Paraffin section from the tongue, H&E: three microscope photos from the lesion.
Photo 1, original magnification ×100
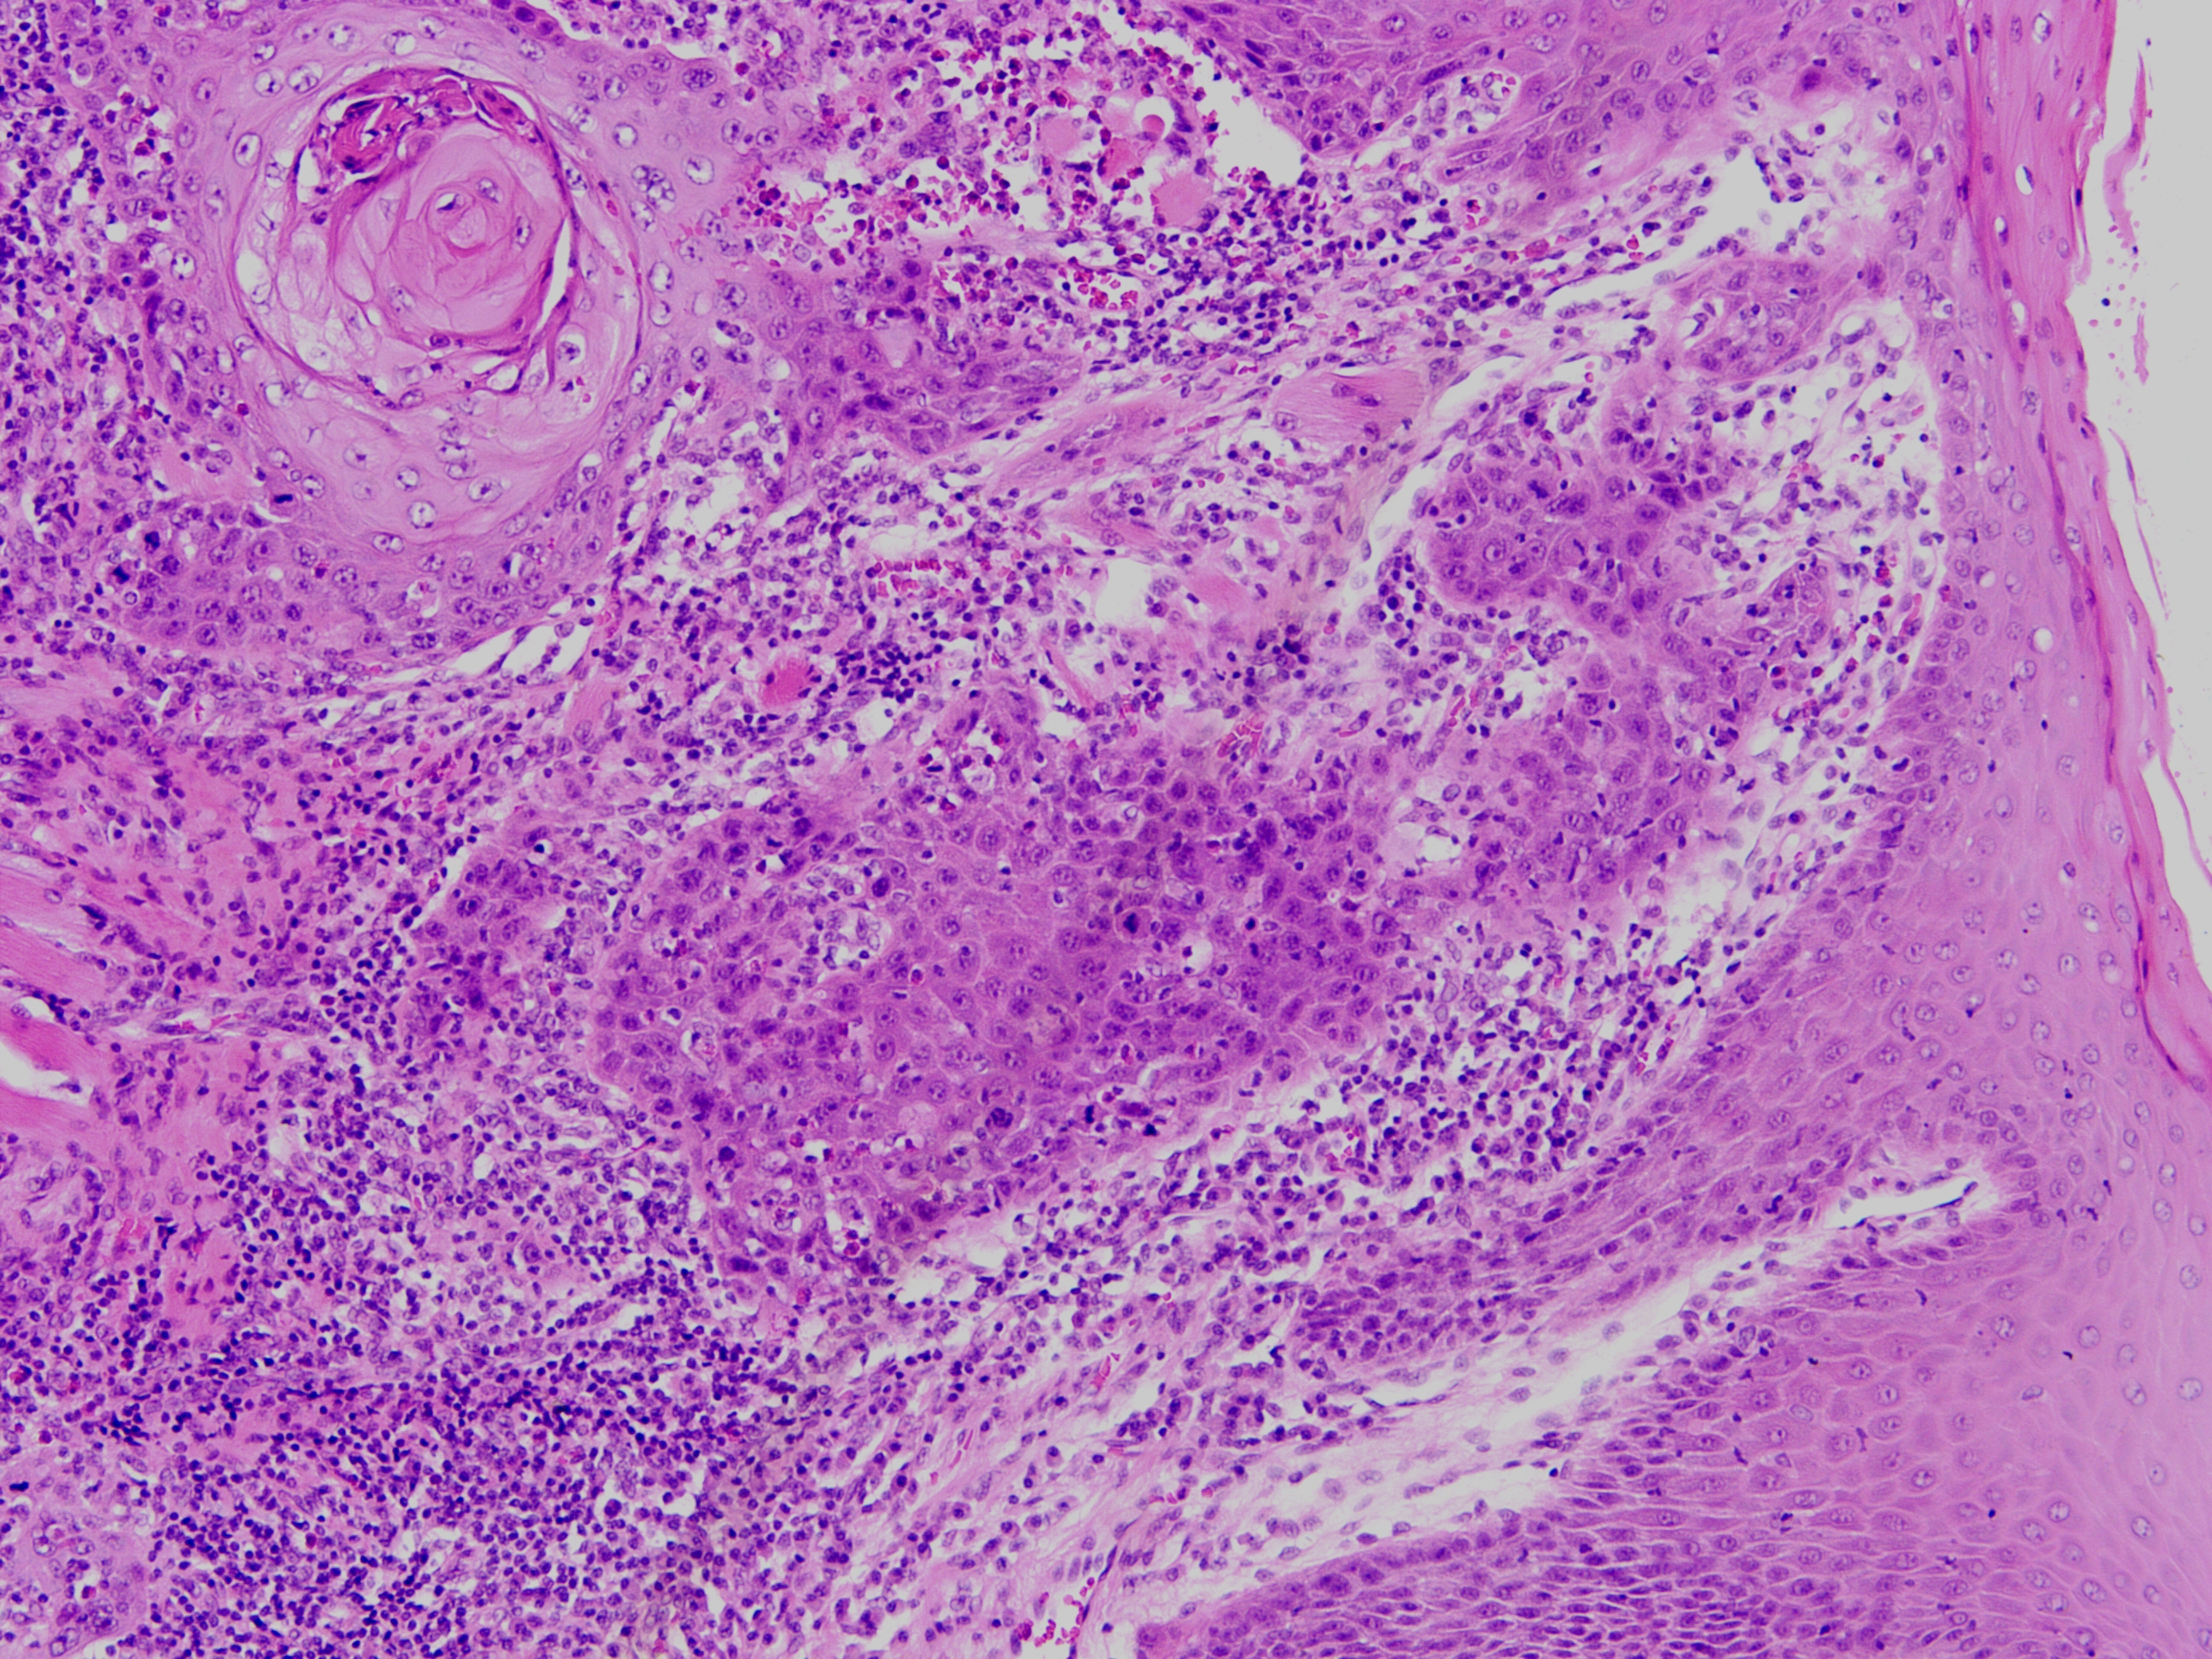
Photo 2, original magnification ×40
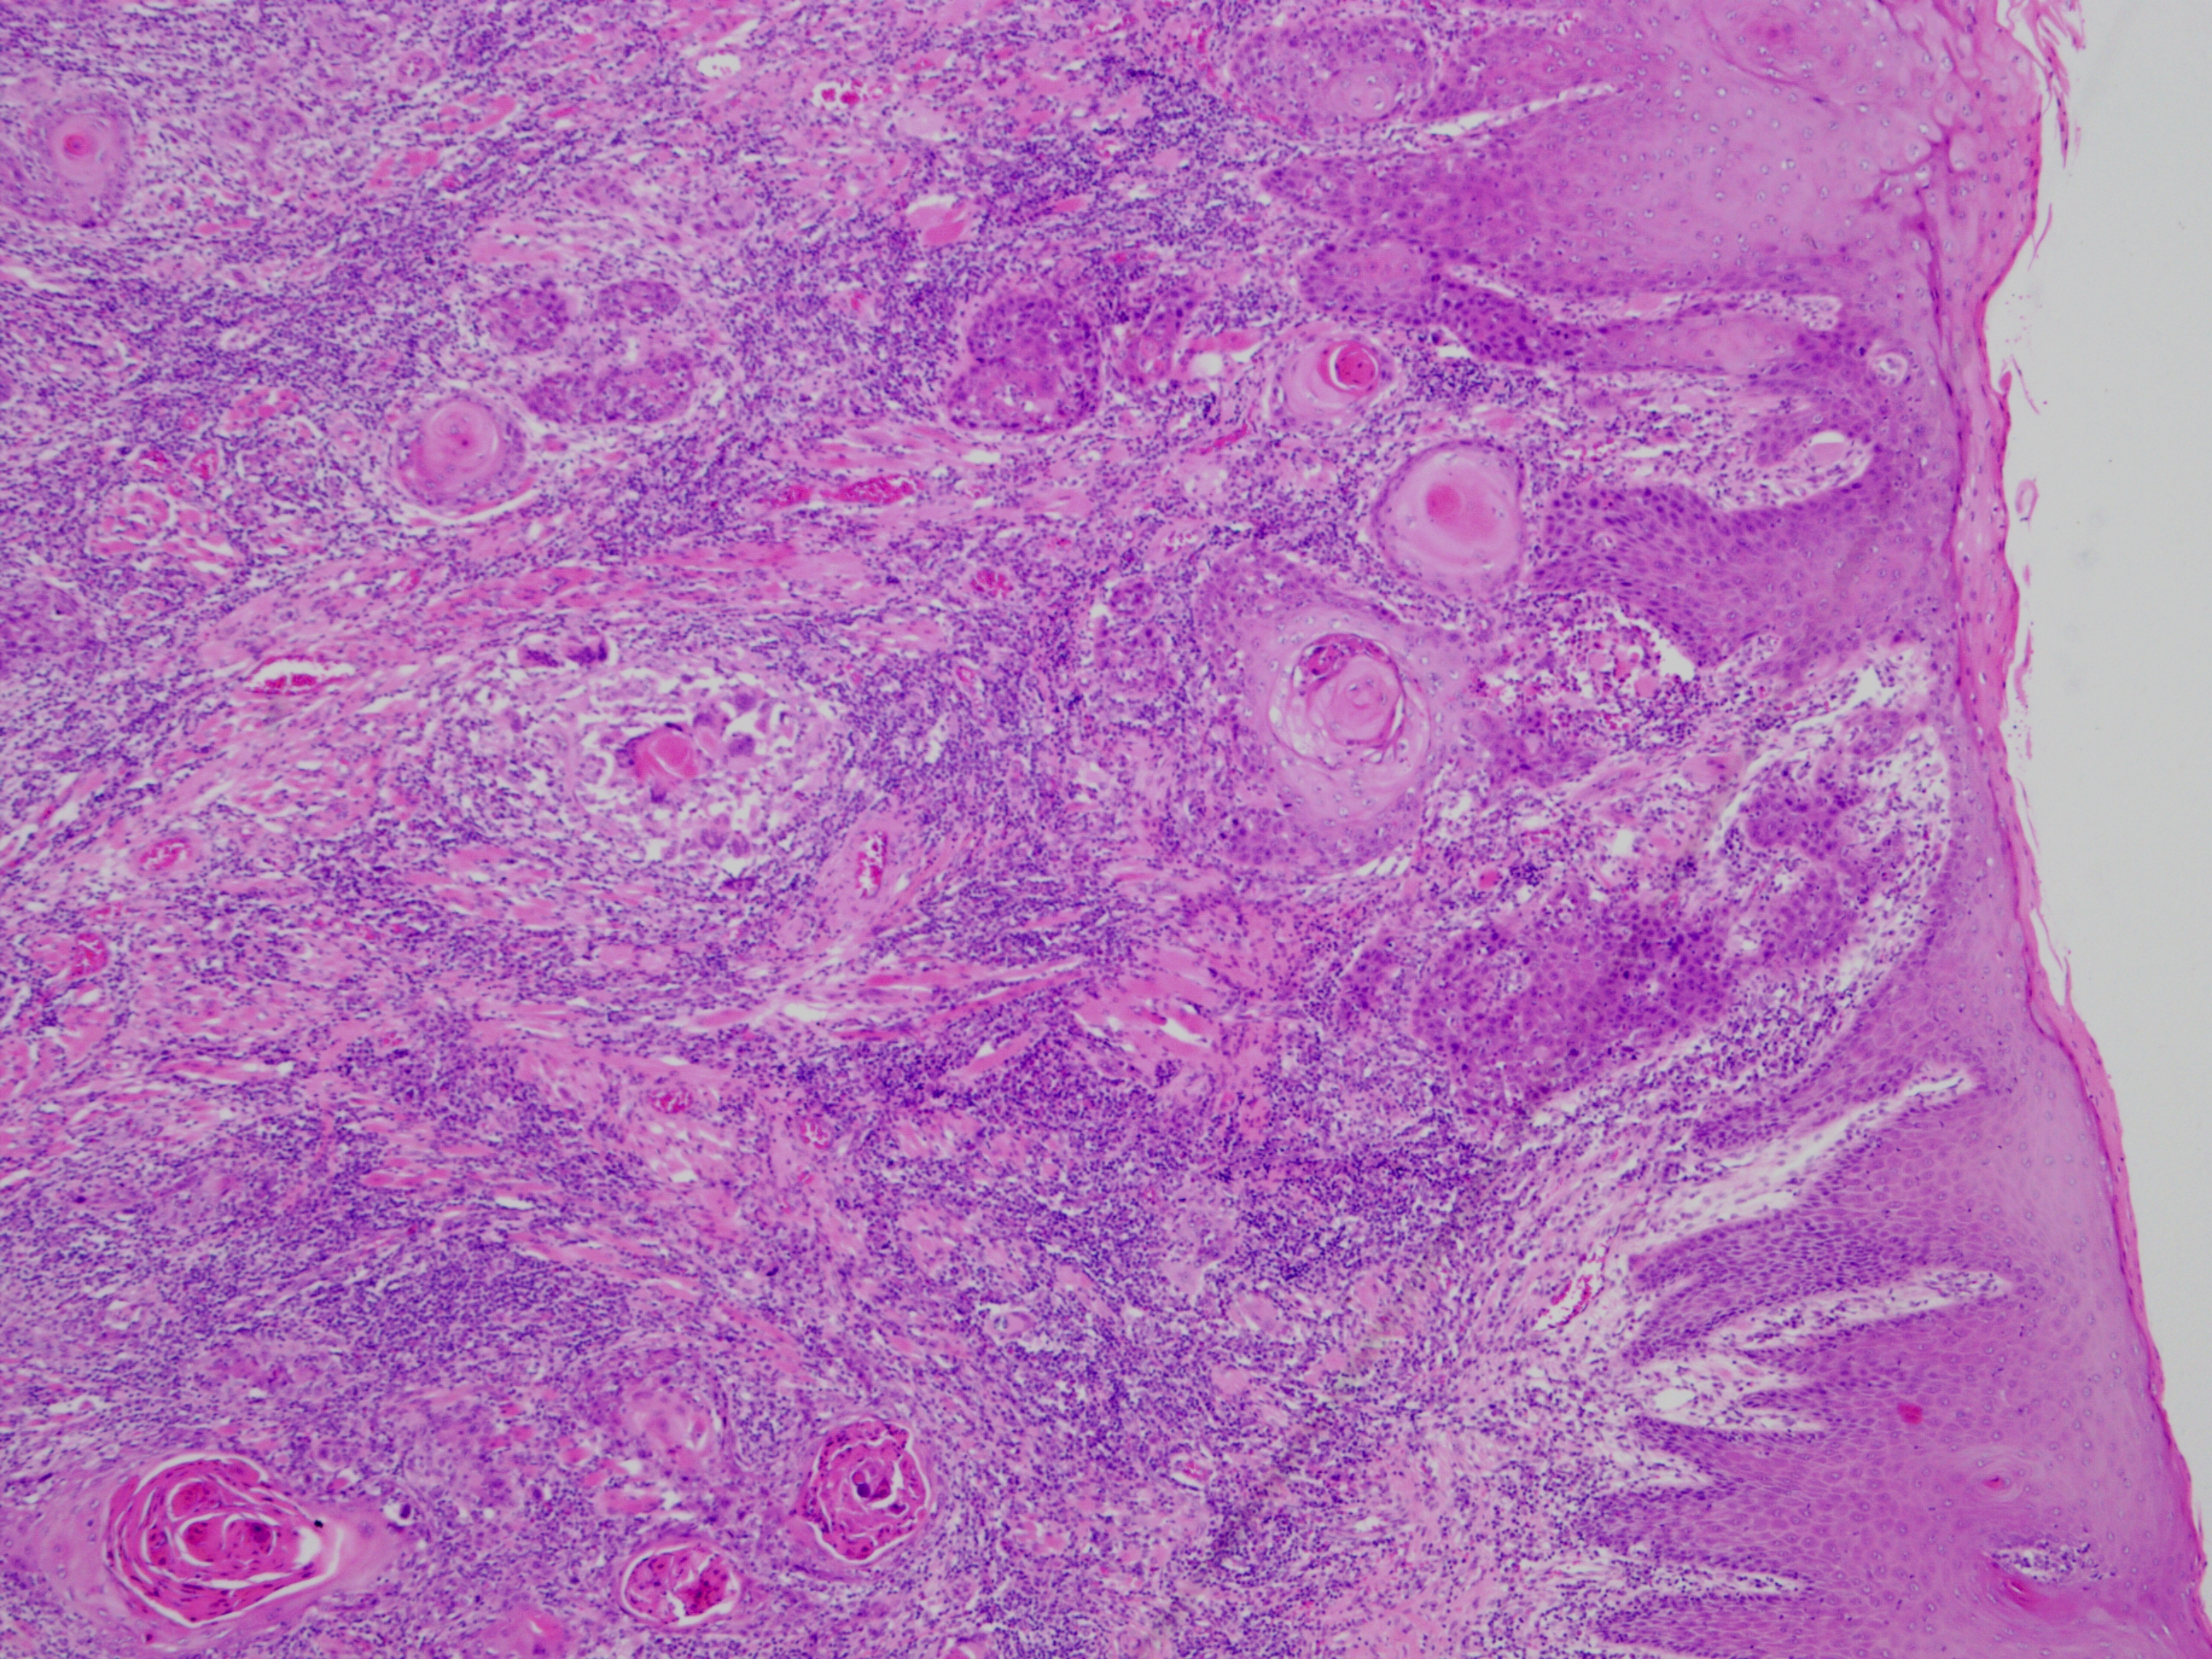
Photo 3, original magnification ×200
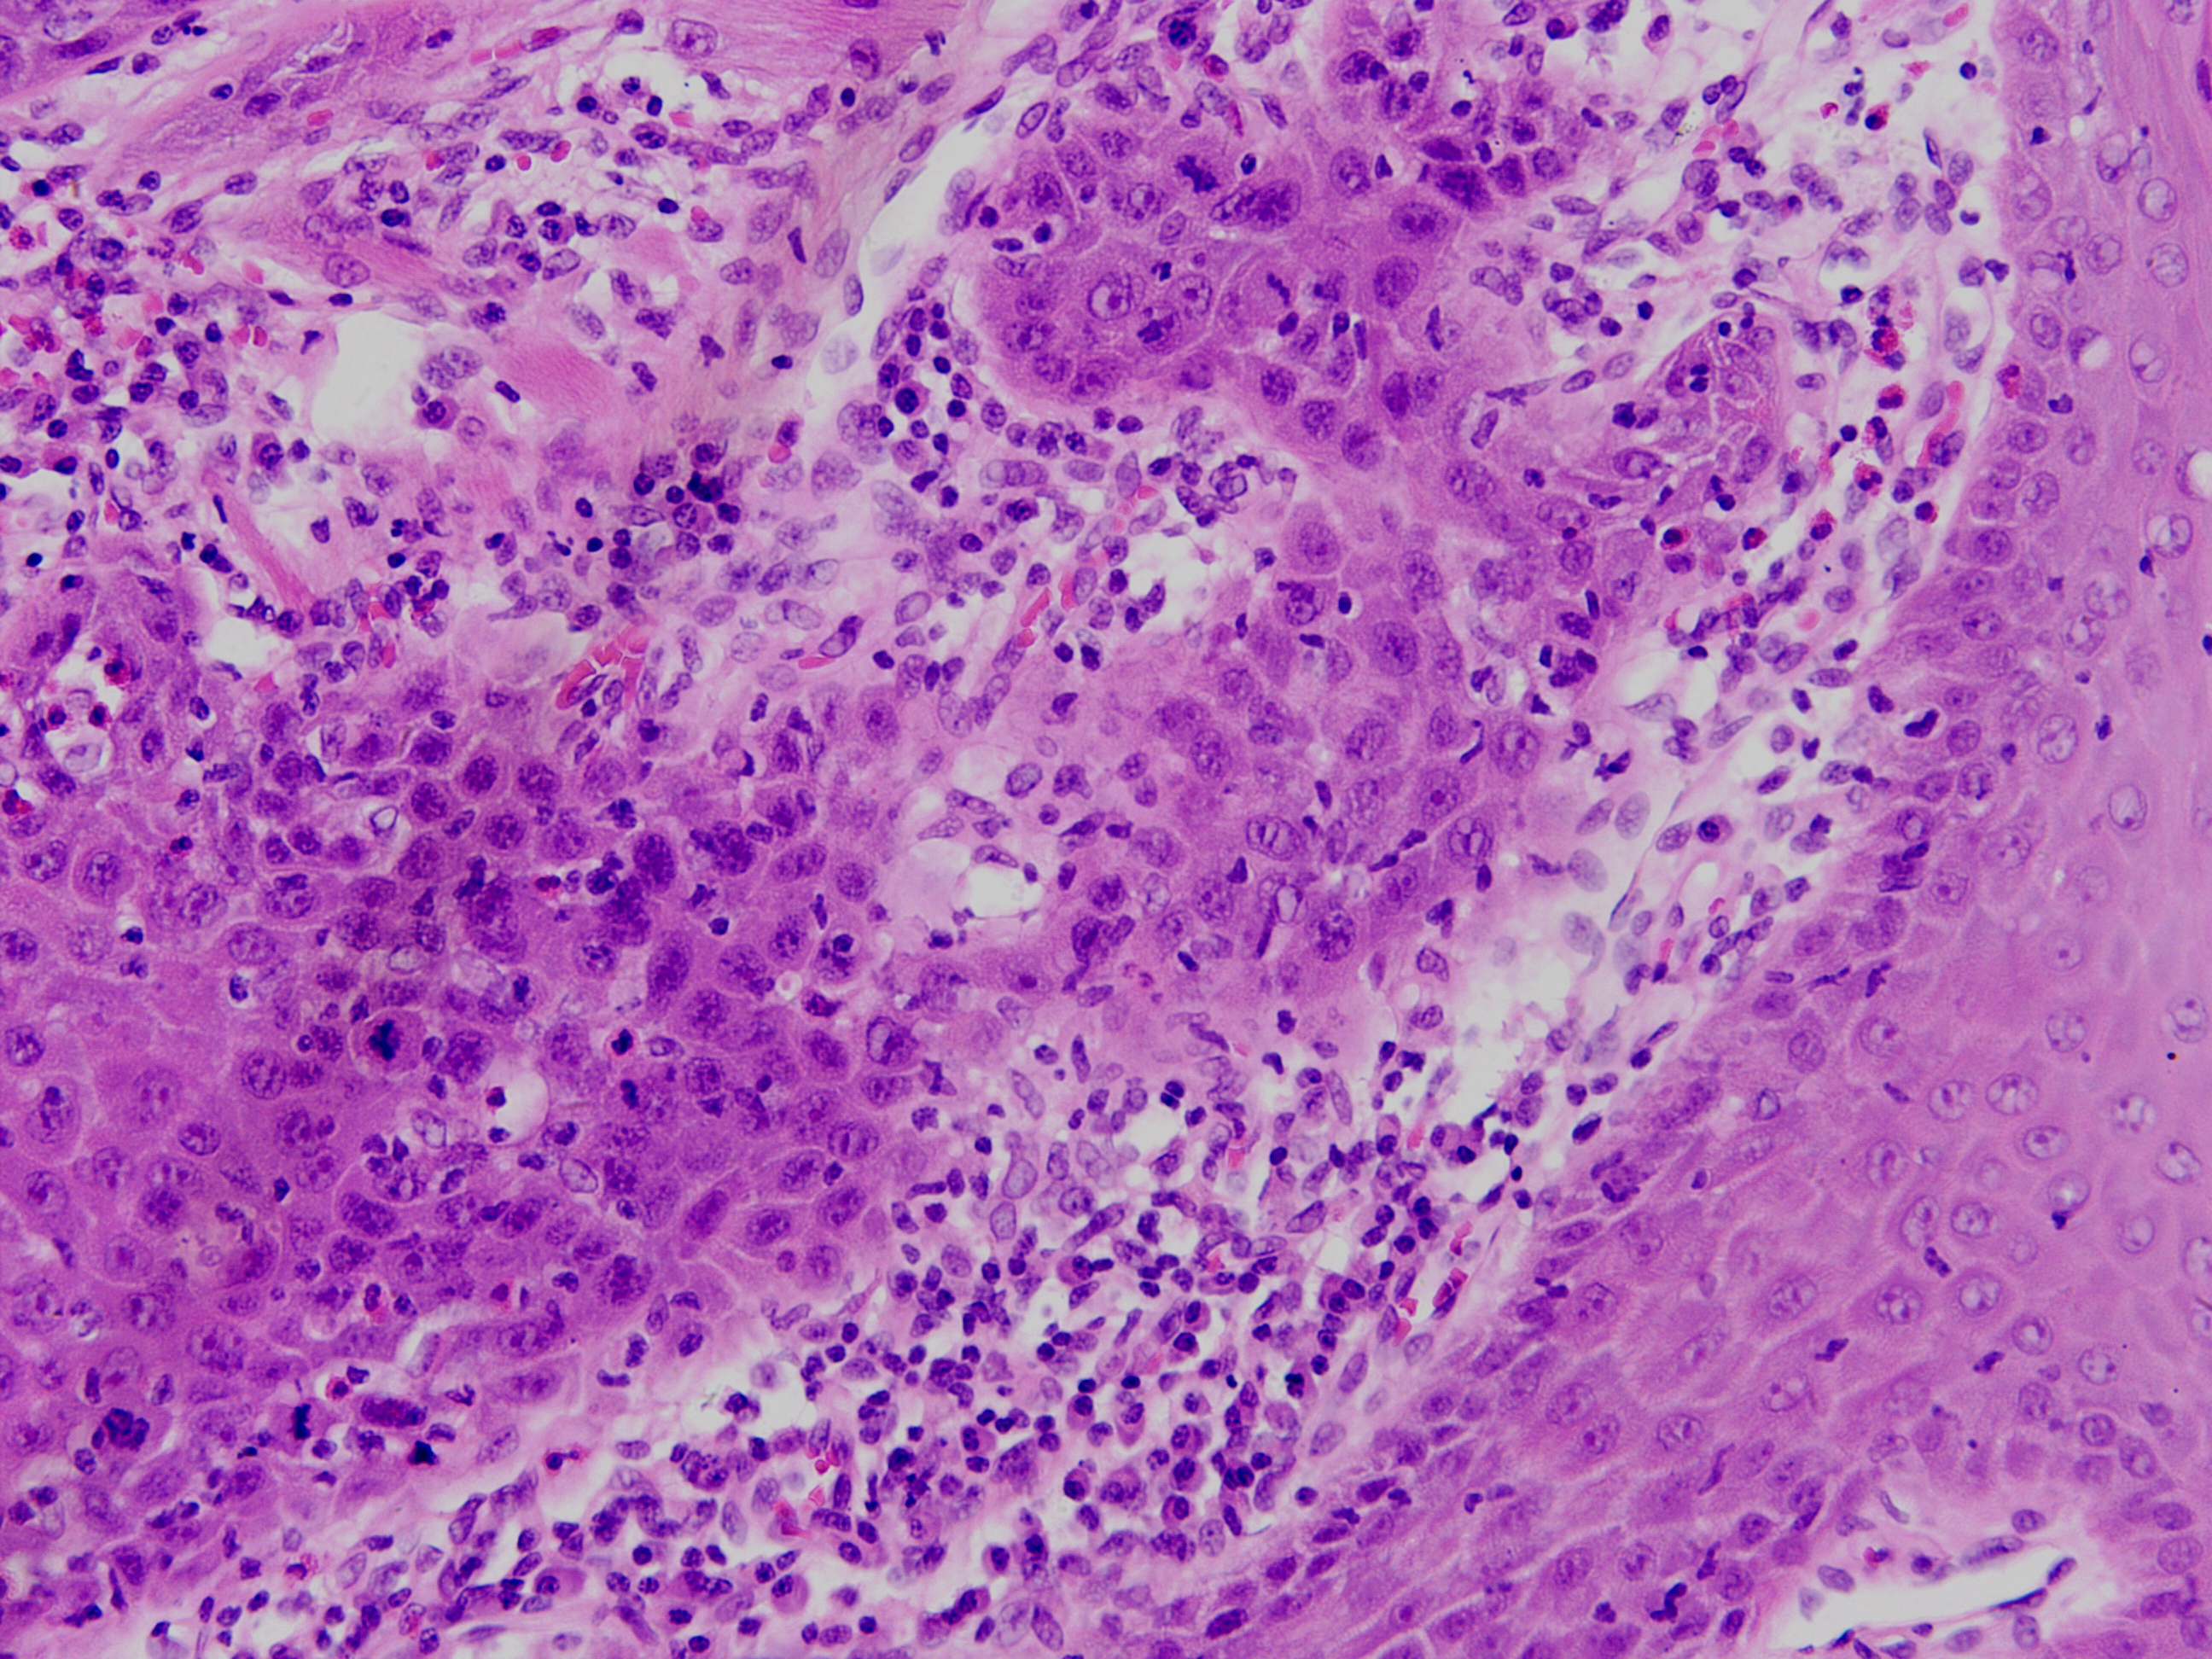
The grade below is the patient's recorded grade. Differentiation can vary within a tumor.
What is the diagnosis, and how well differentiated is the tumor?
Moderately differentiated squamous cell carcinoma of the tongue.